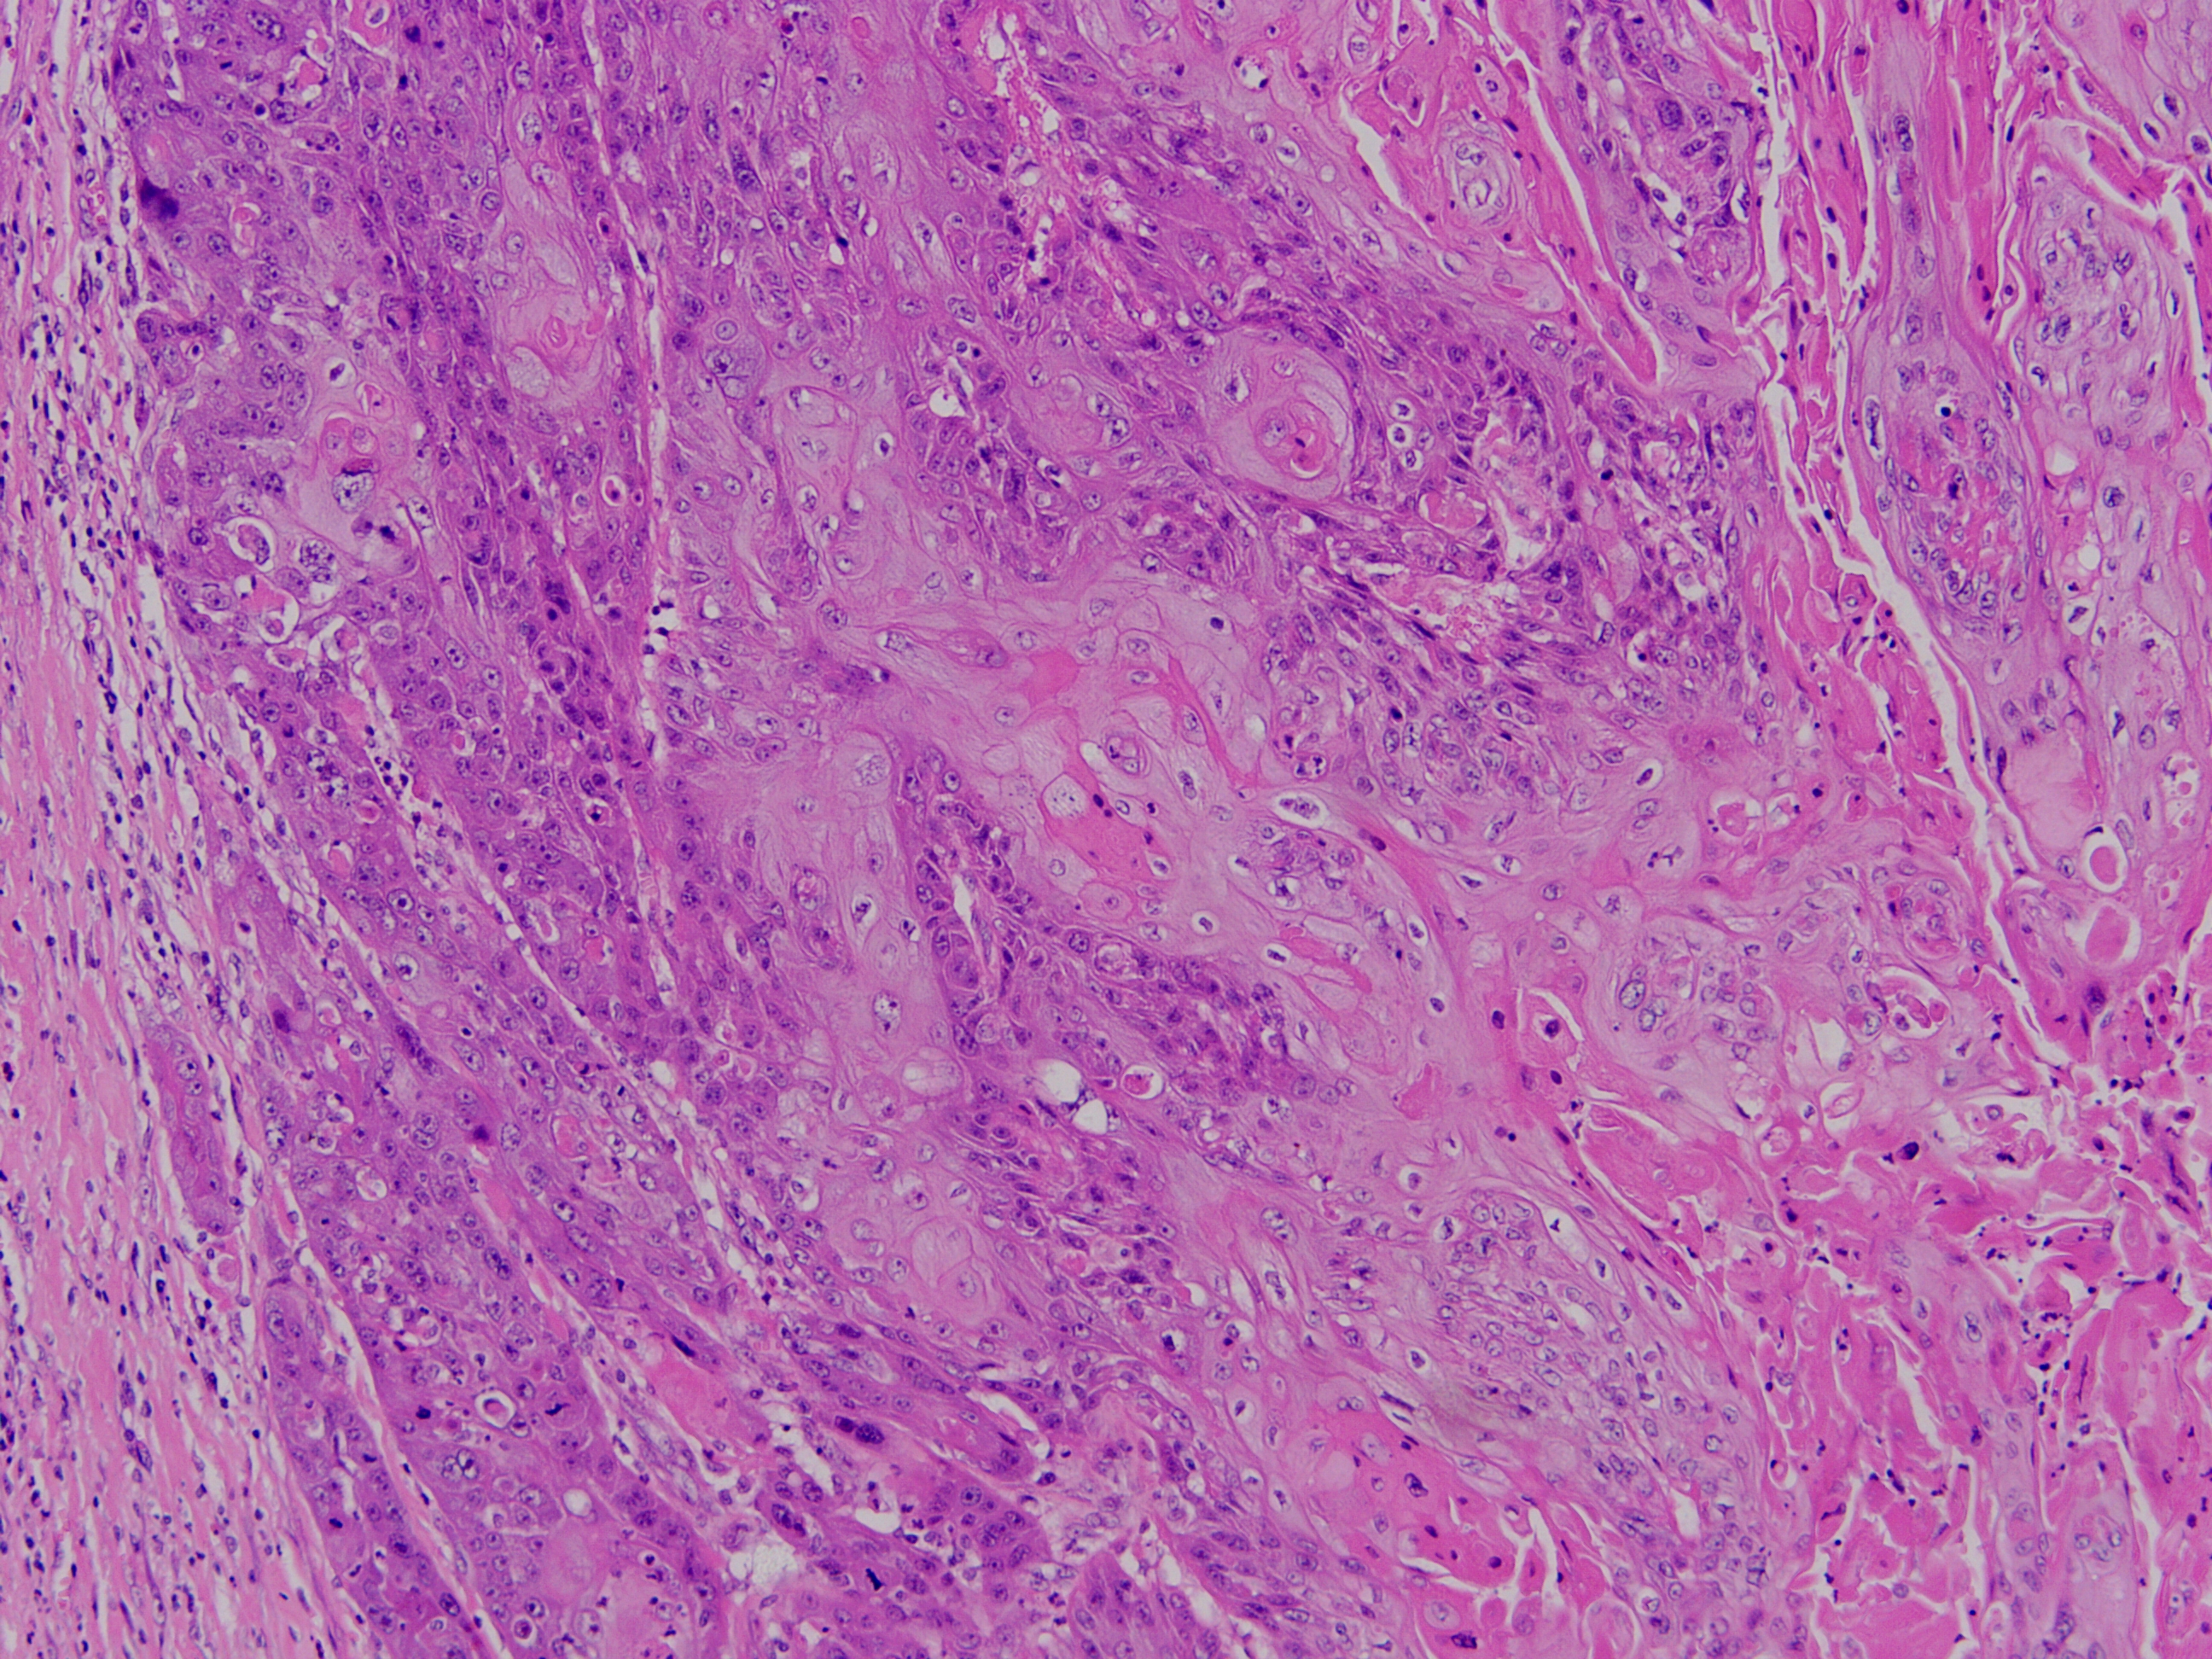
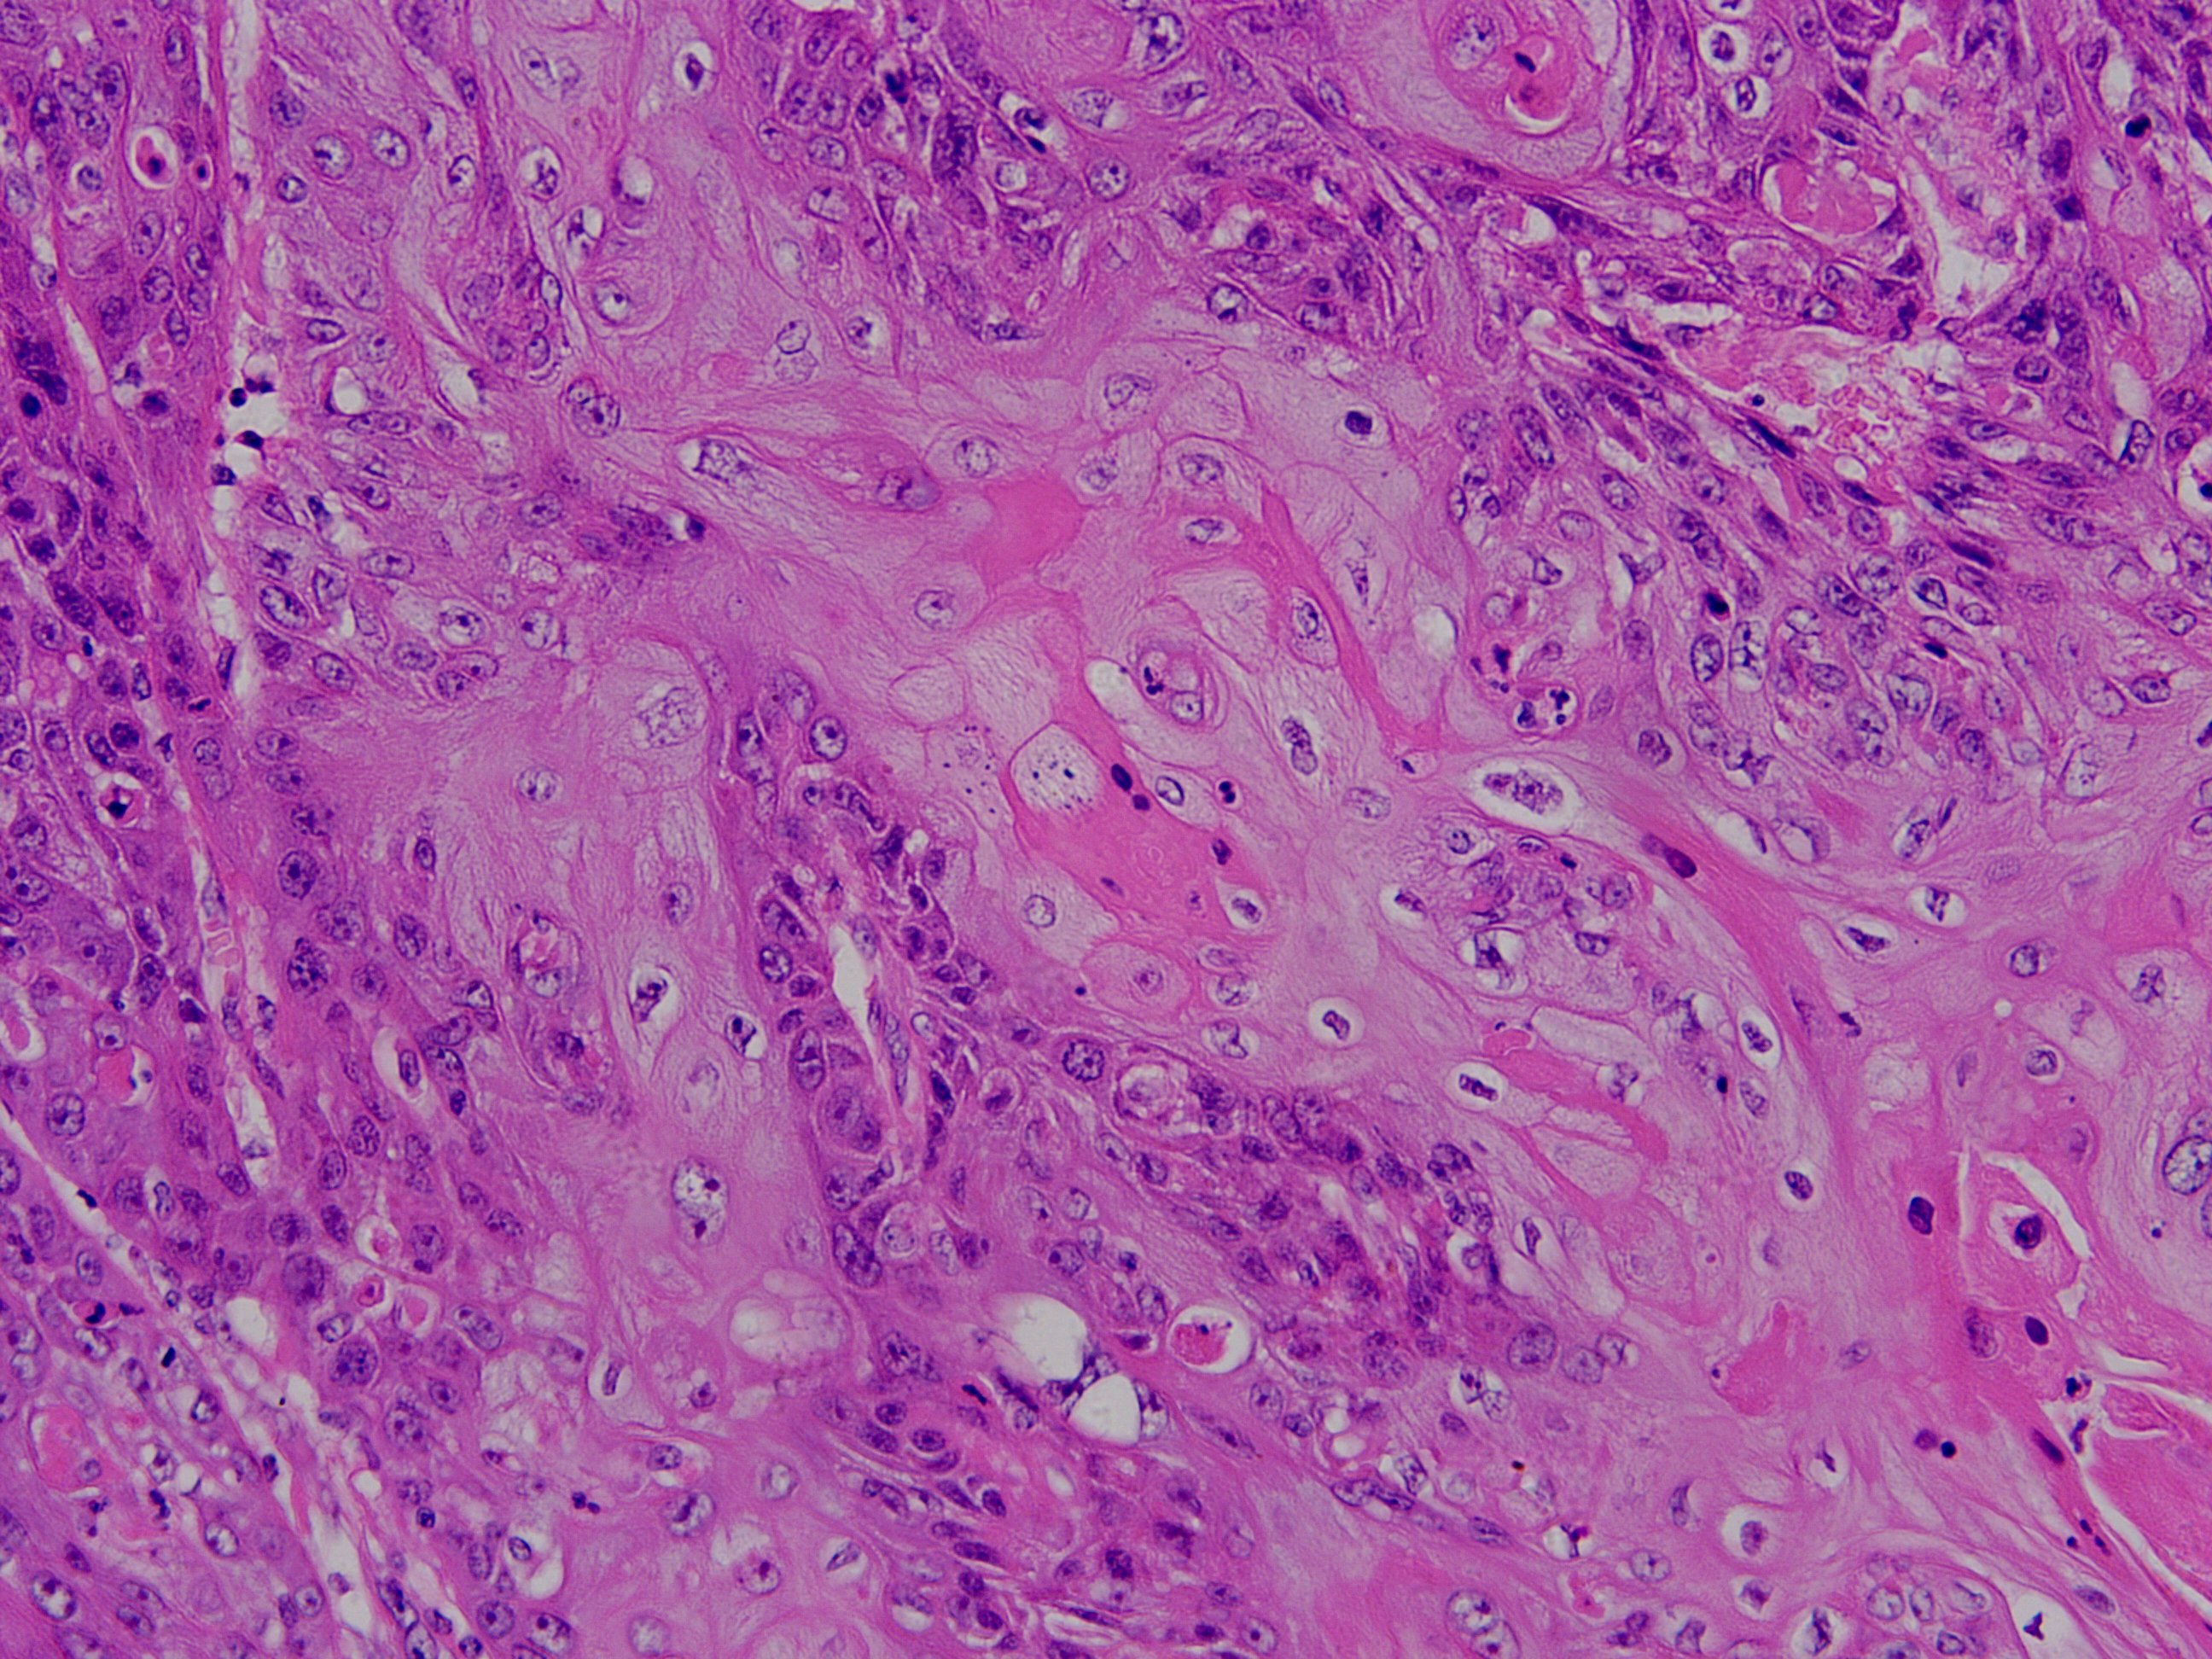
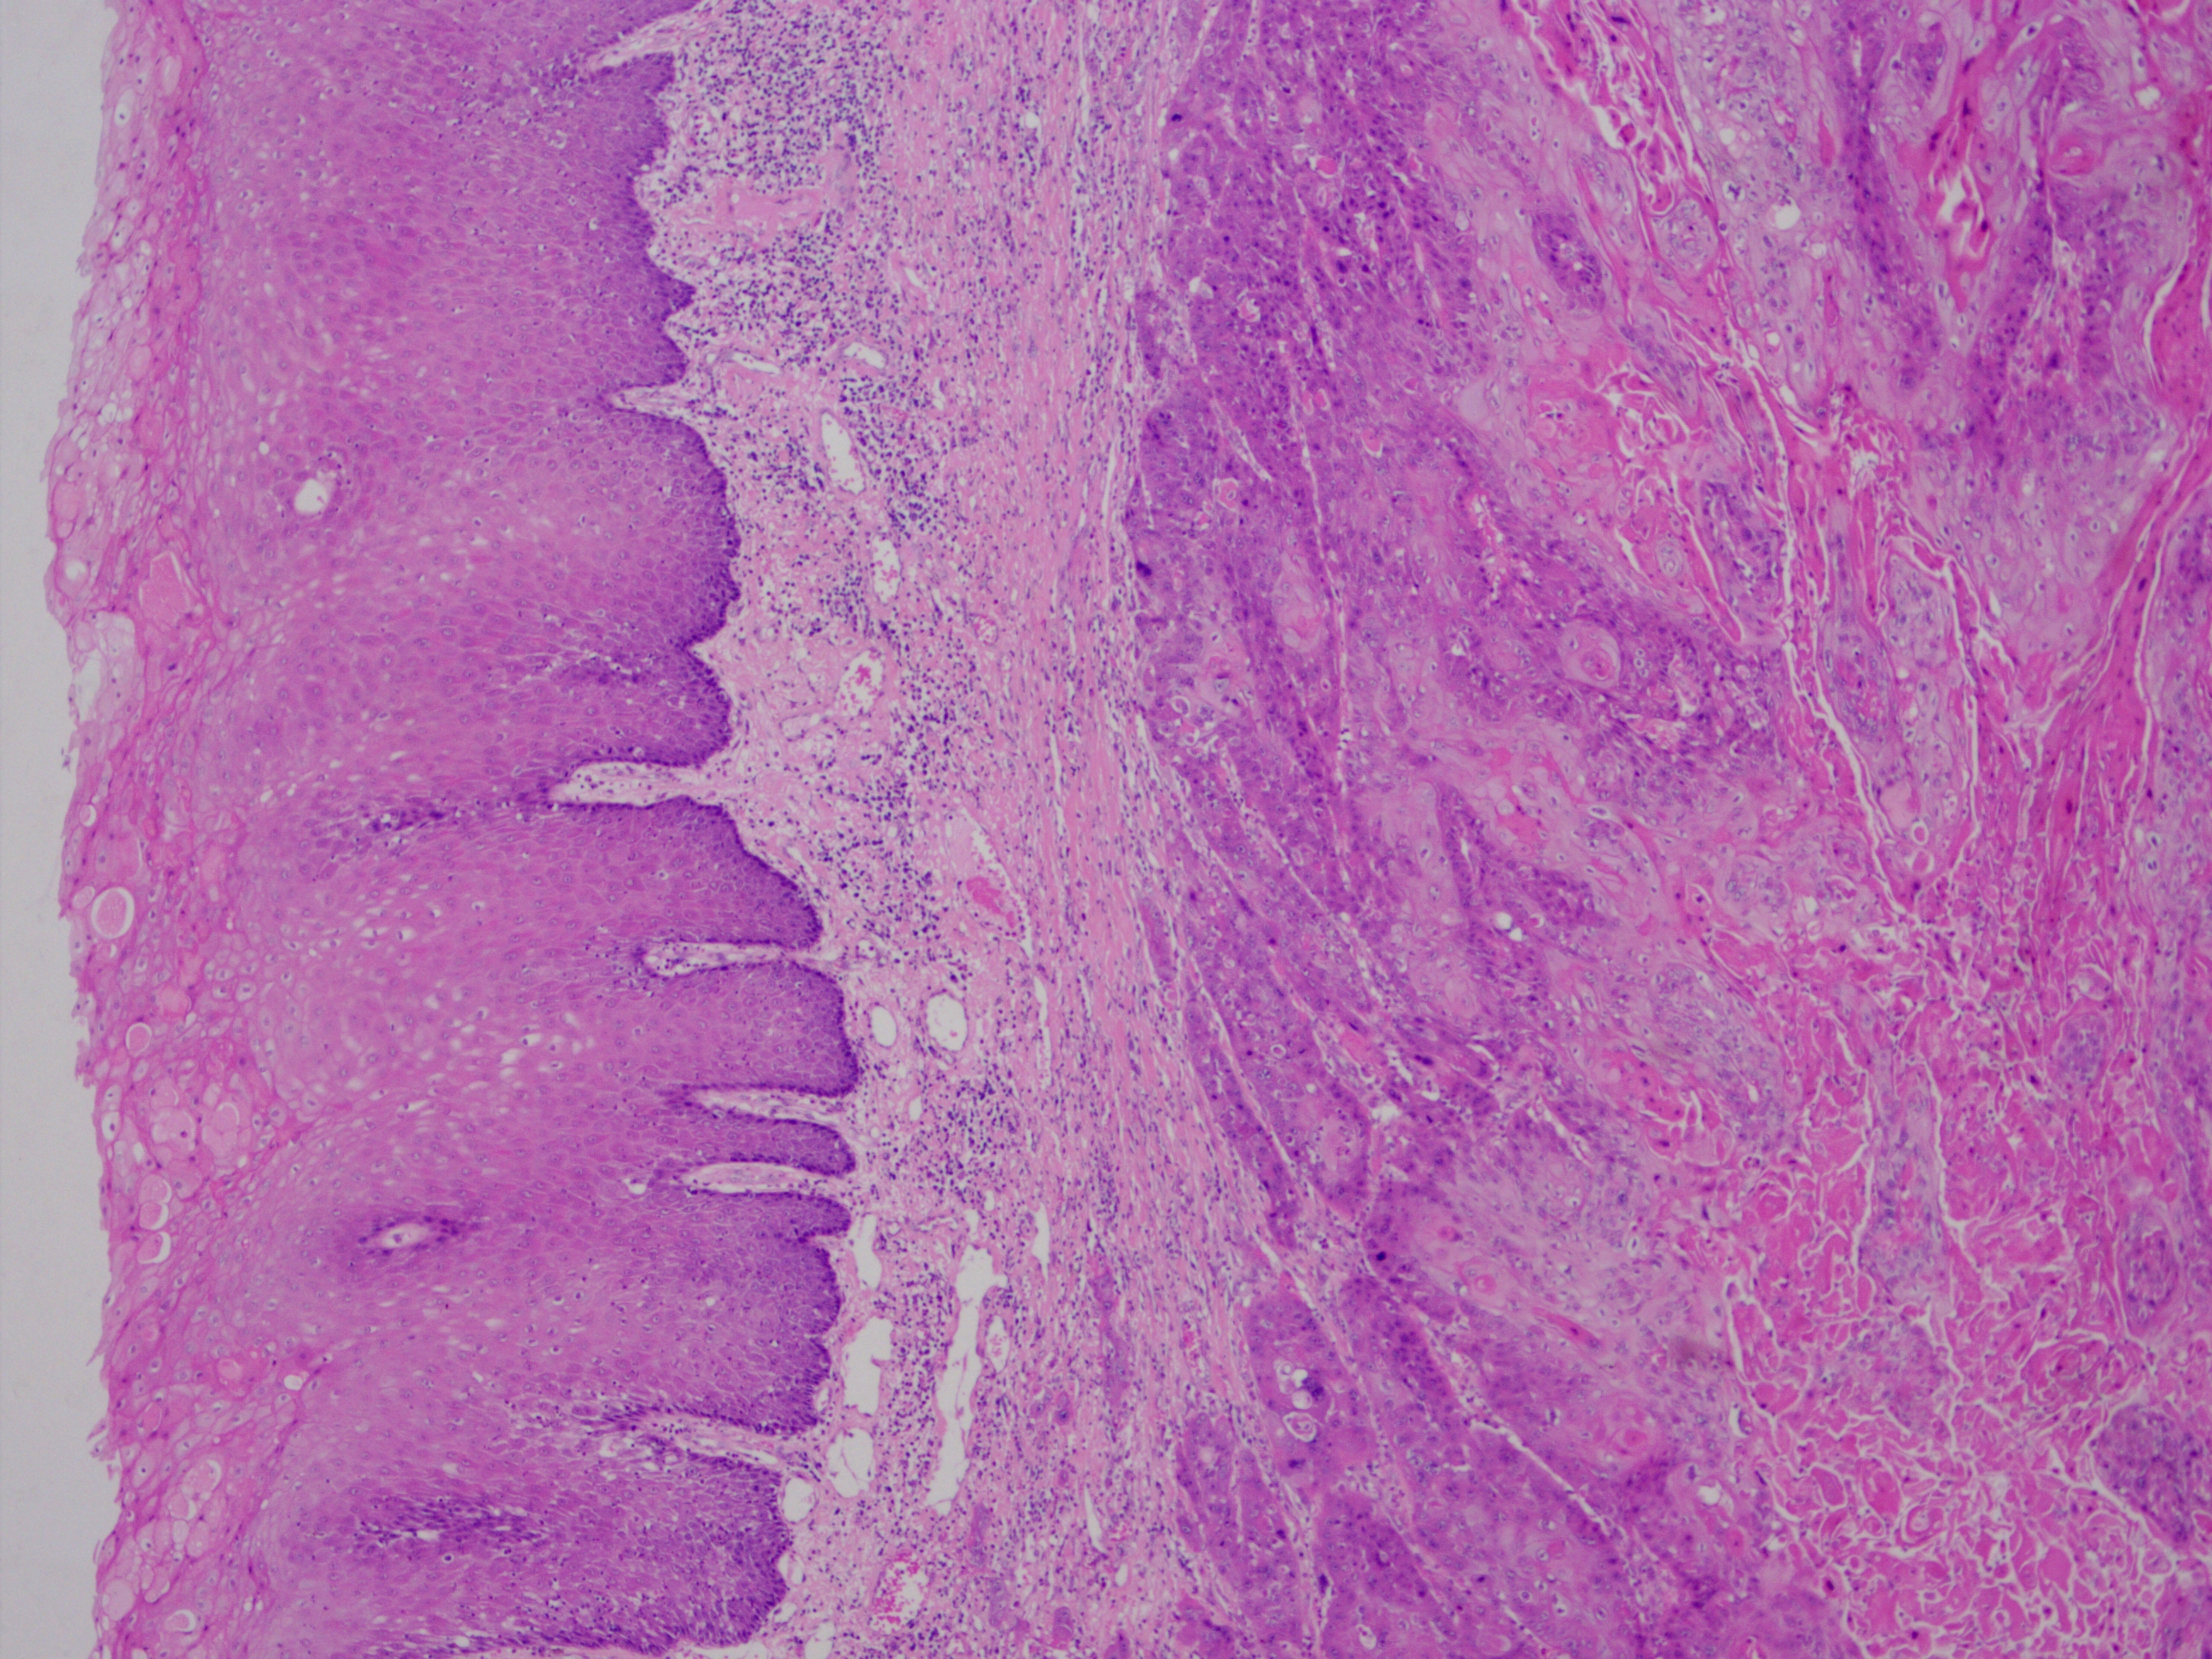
Hematoxylin and eosin section from the gingiva or jaw, with the lesion photographed through the microscope at ×100, ×200 and ×40, in that order.
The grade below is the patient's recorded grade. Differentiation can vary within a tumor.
The tumor was diagnosed as oral squamous cell carcinoma, moderately differentiated.